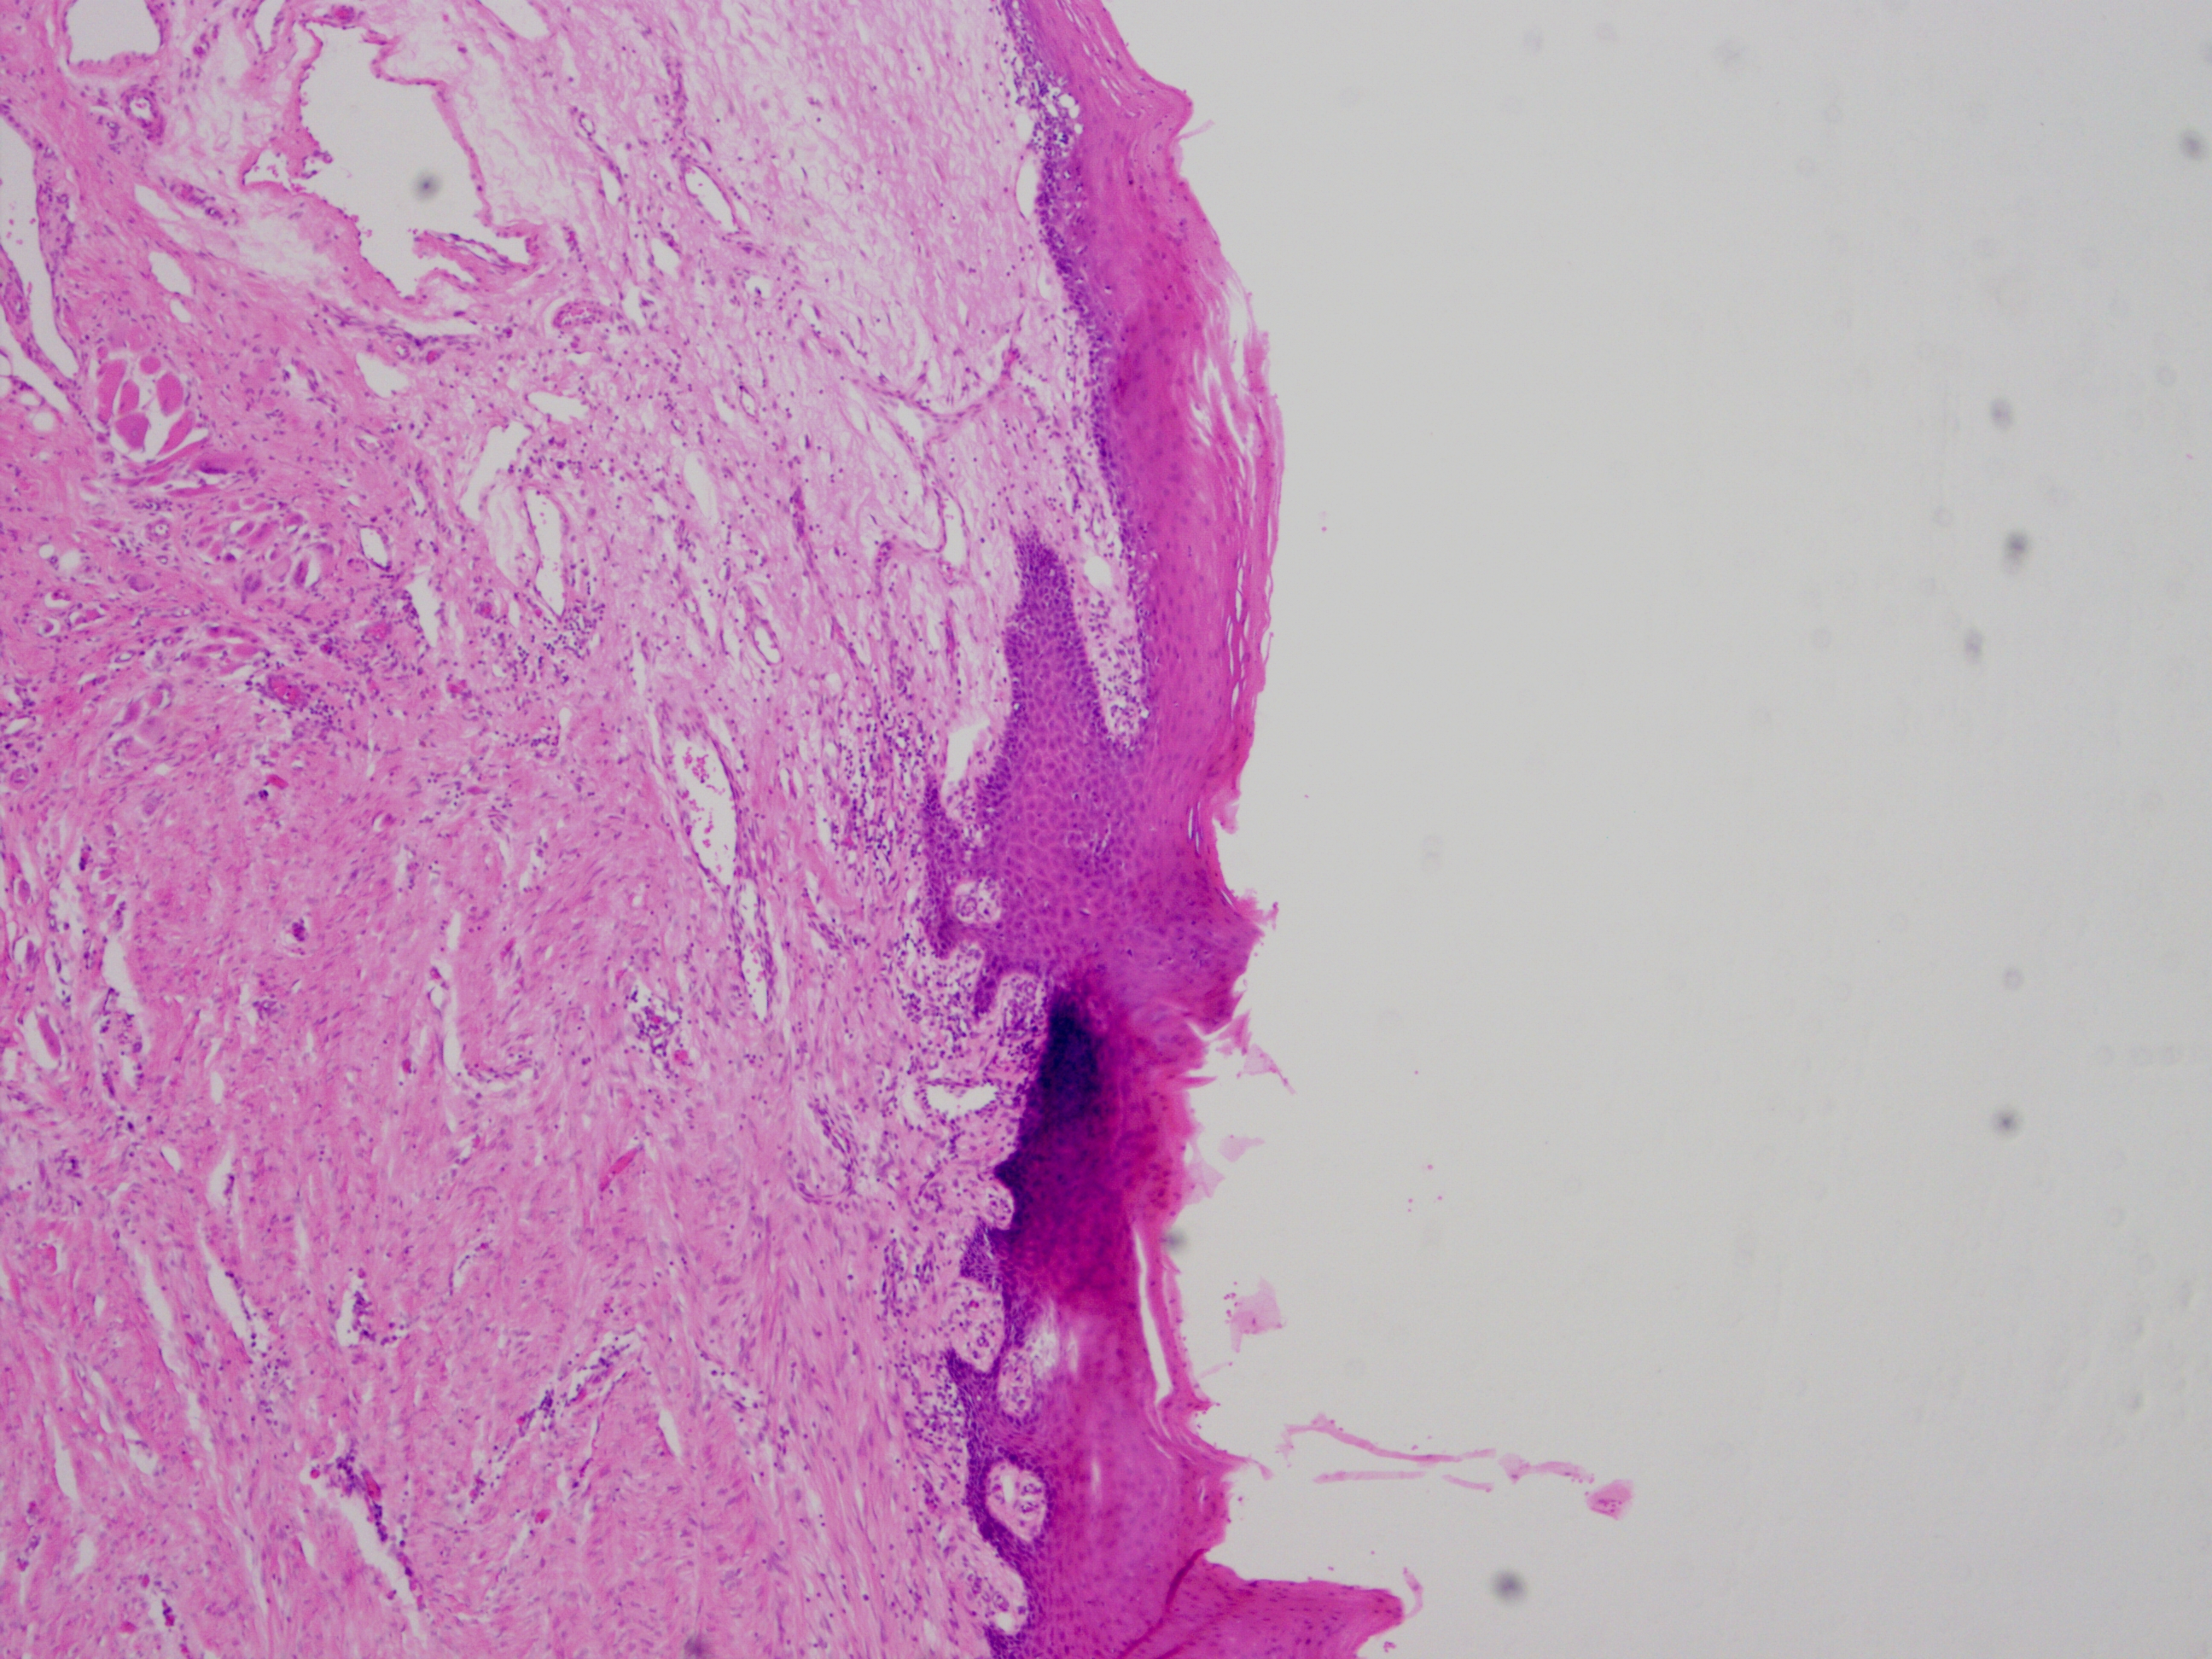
Image 1: H&E stain, original magnification ×40.
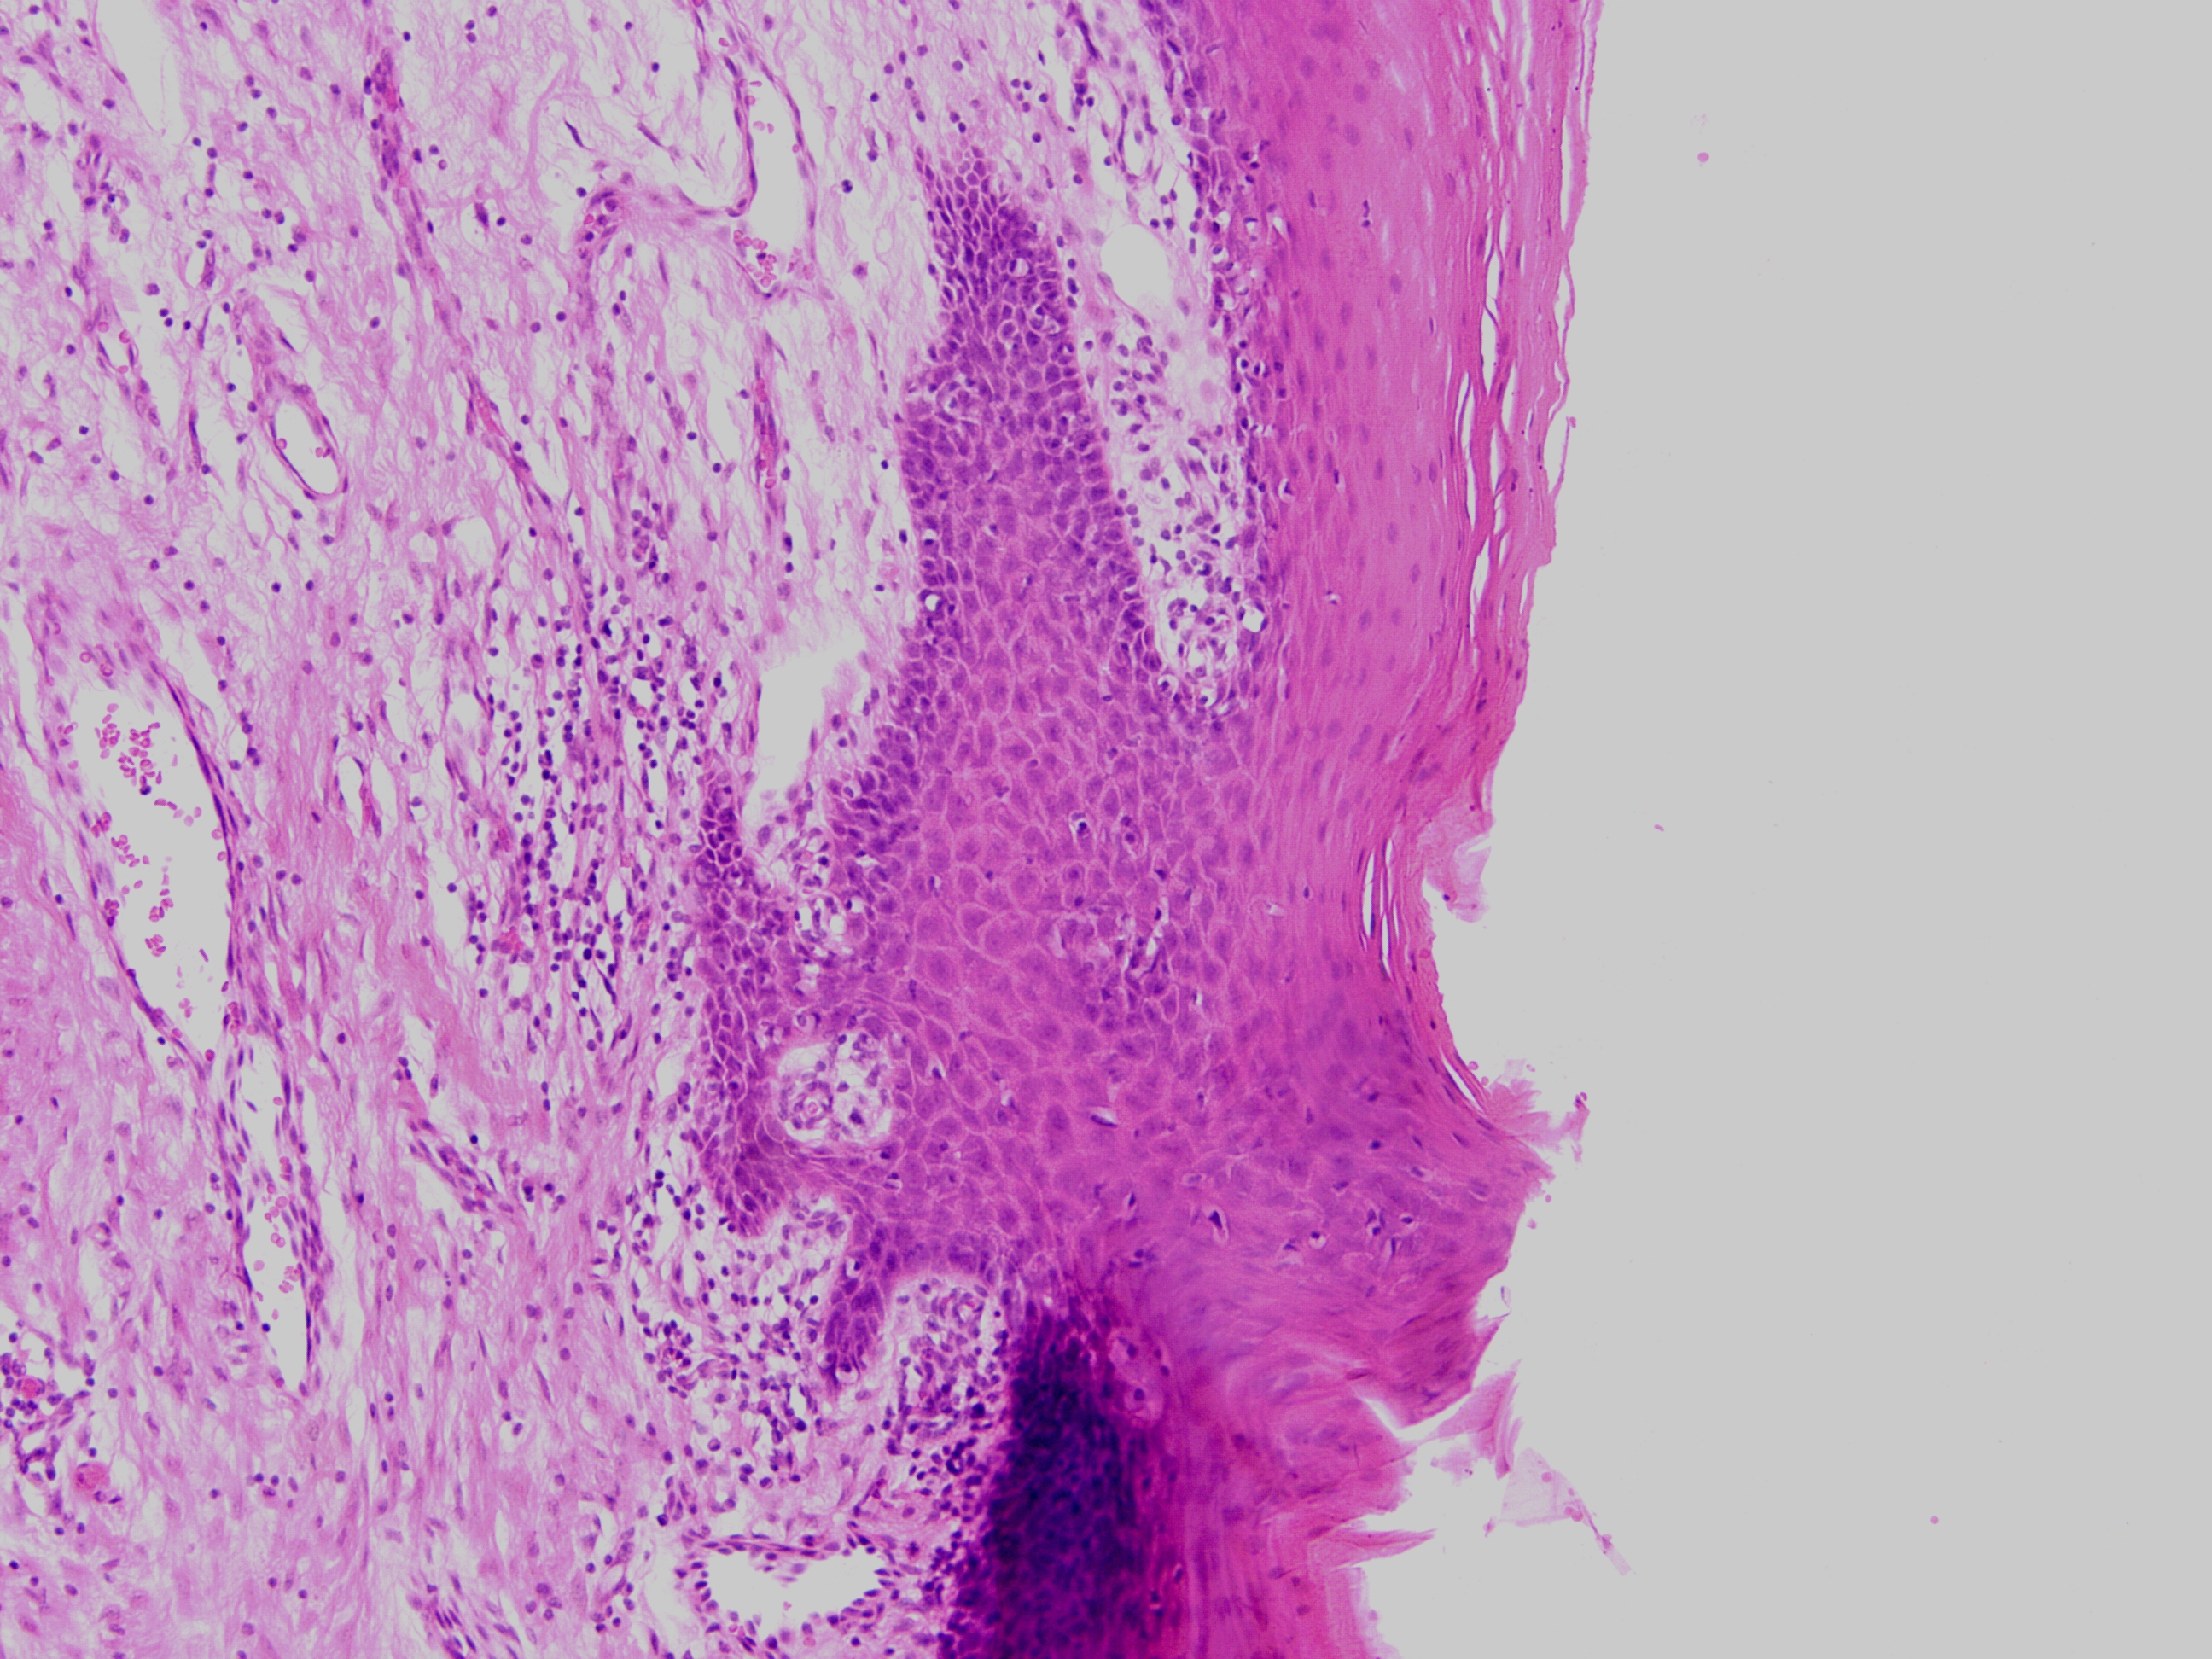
Image 2: H&E stain, original magnification ×100.
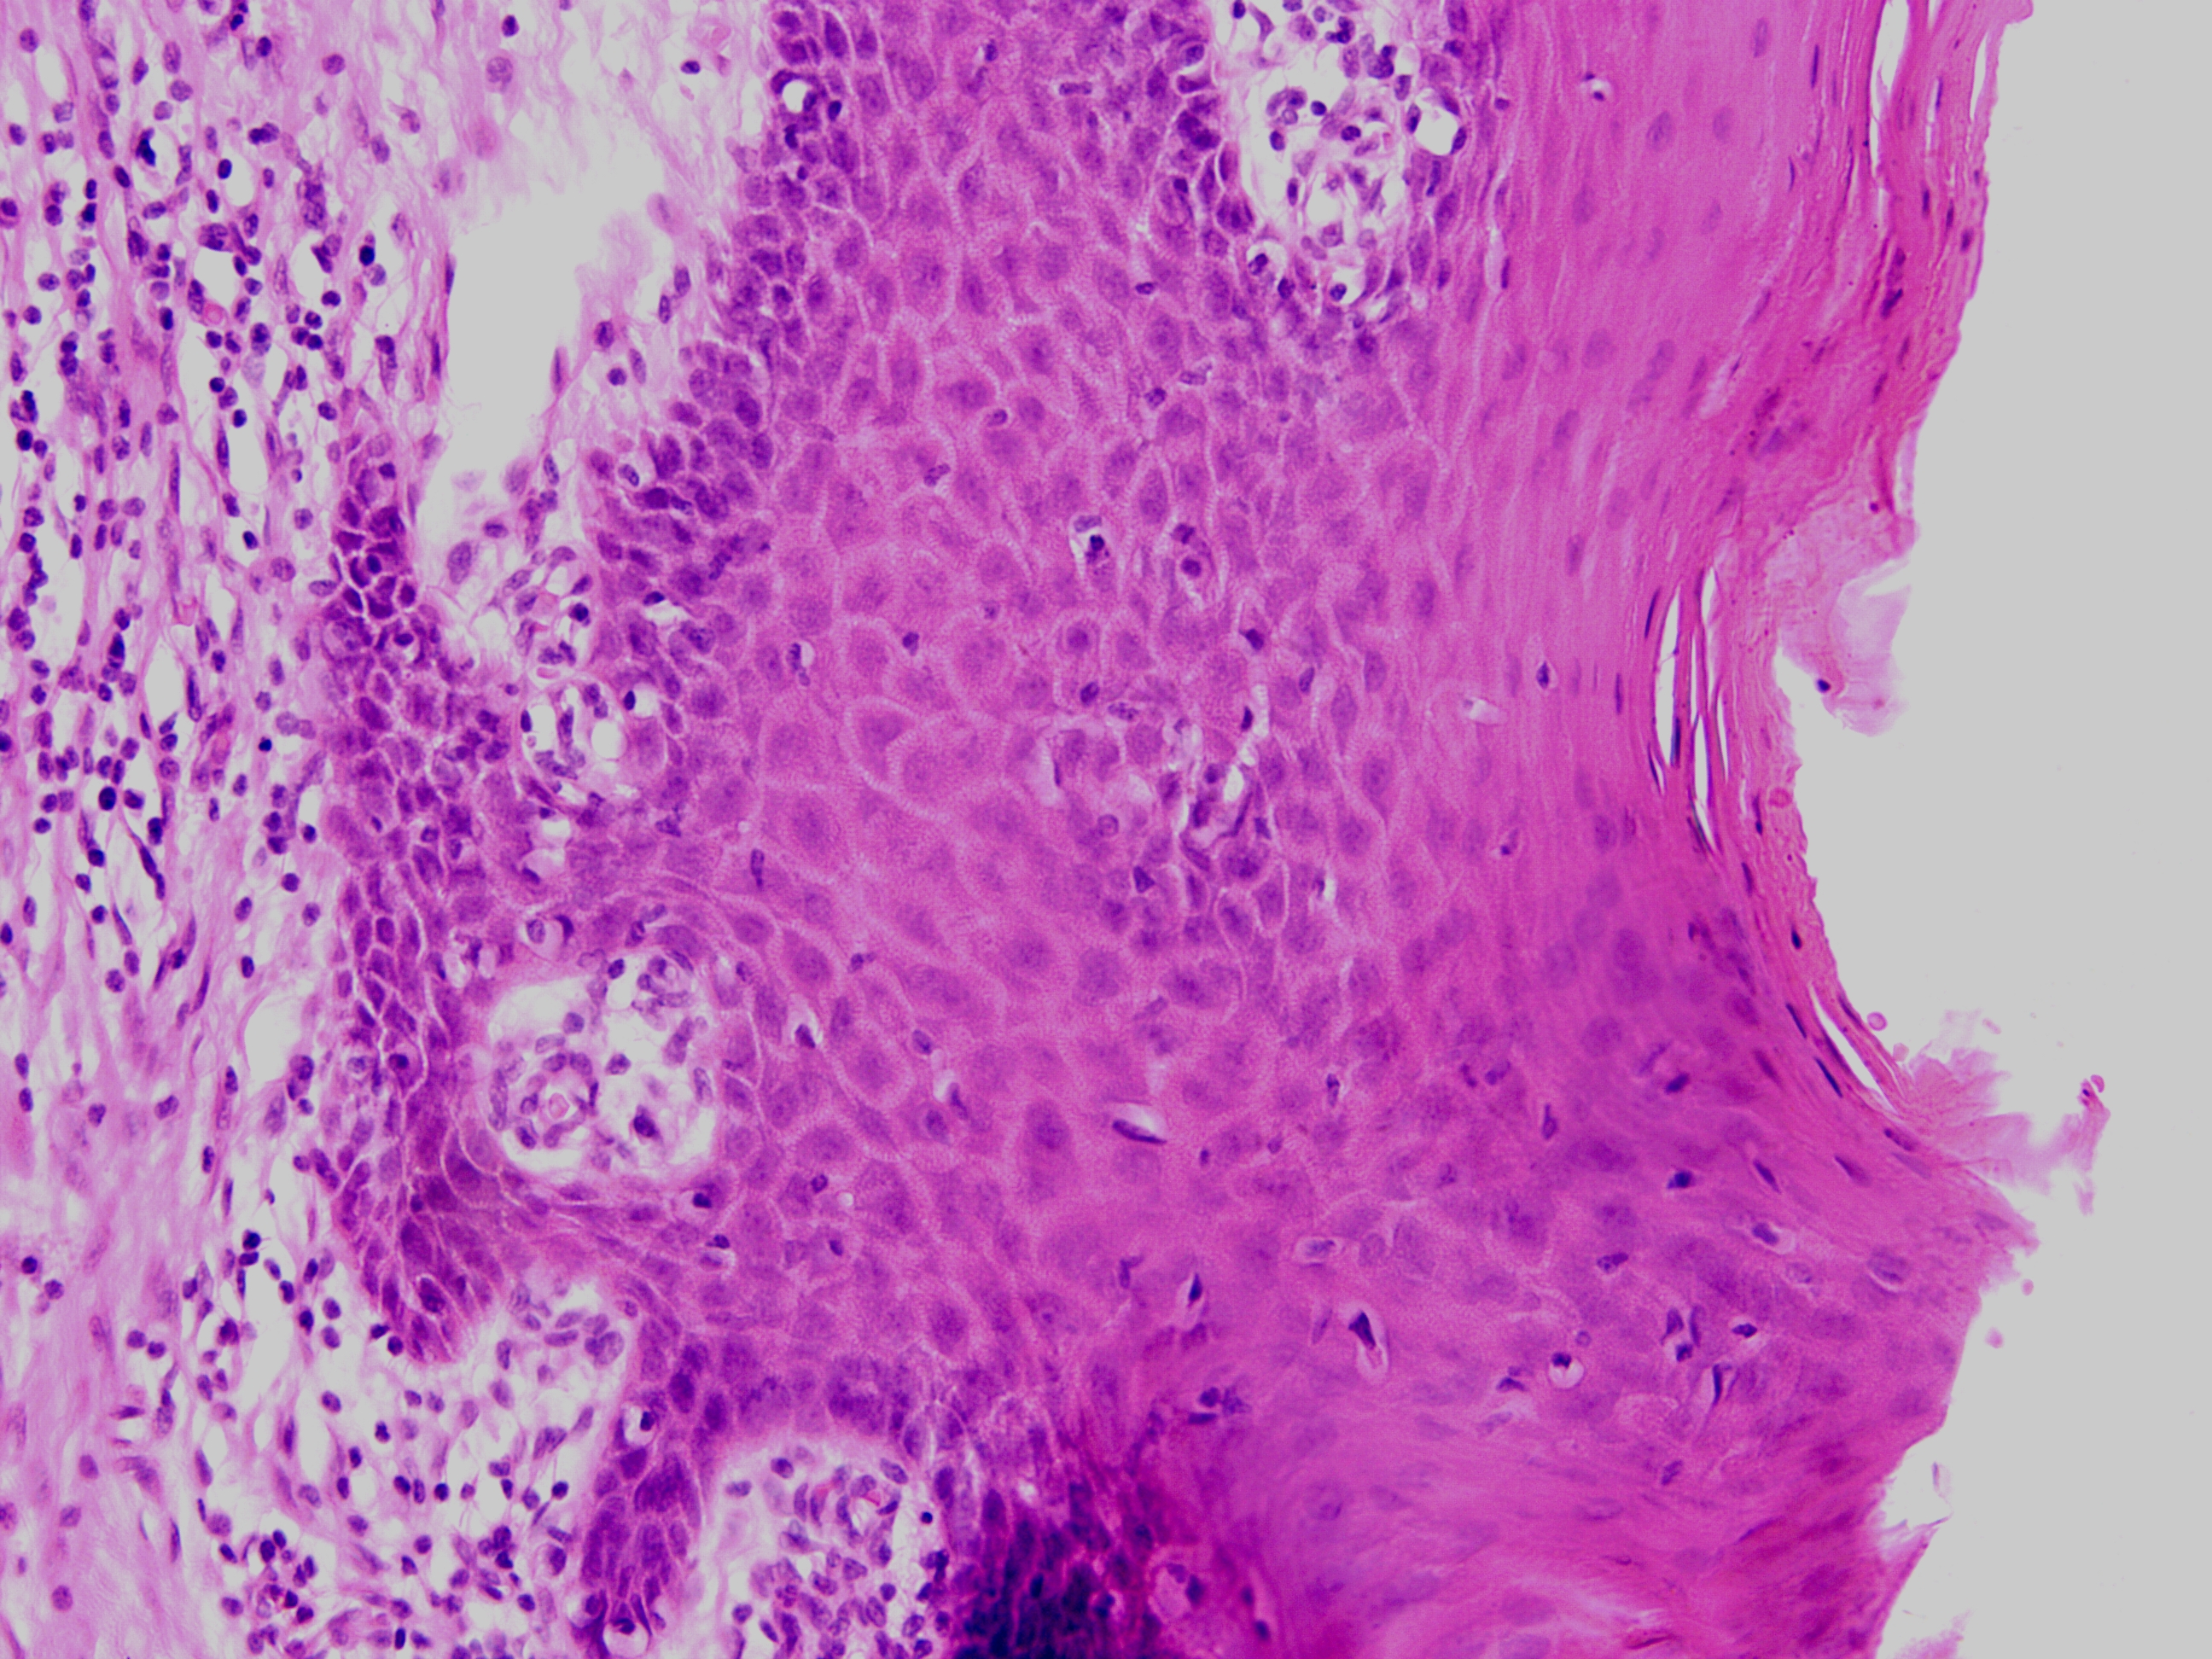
Image 3: H&E stain, original magnification ×200.
H&E section from the tongue showing part of the removed tissue.
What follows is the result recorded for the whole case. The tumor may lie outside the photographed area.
The tumor was diagnosed as squamous cell carcinoma of the tongue. The record does not list perineural invasion, intravascular tumor emboli or lymph node metastasis. The surgical margin was clear of tumor.